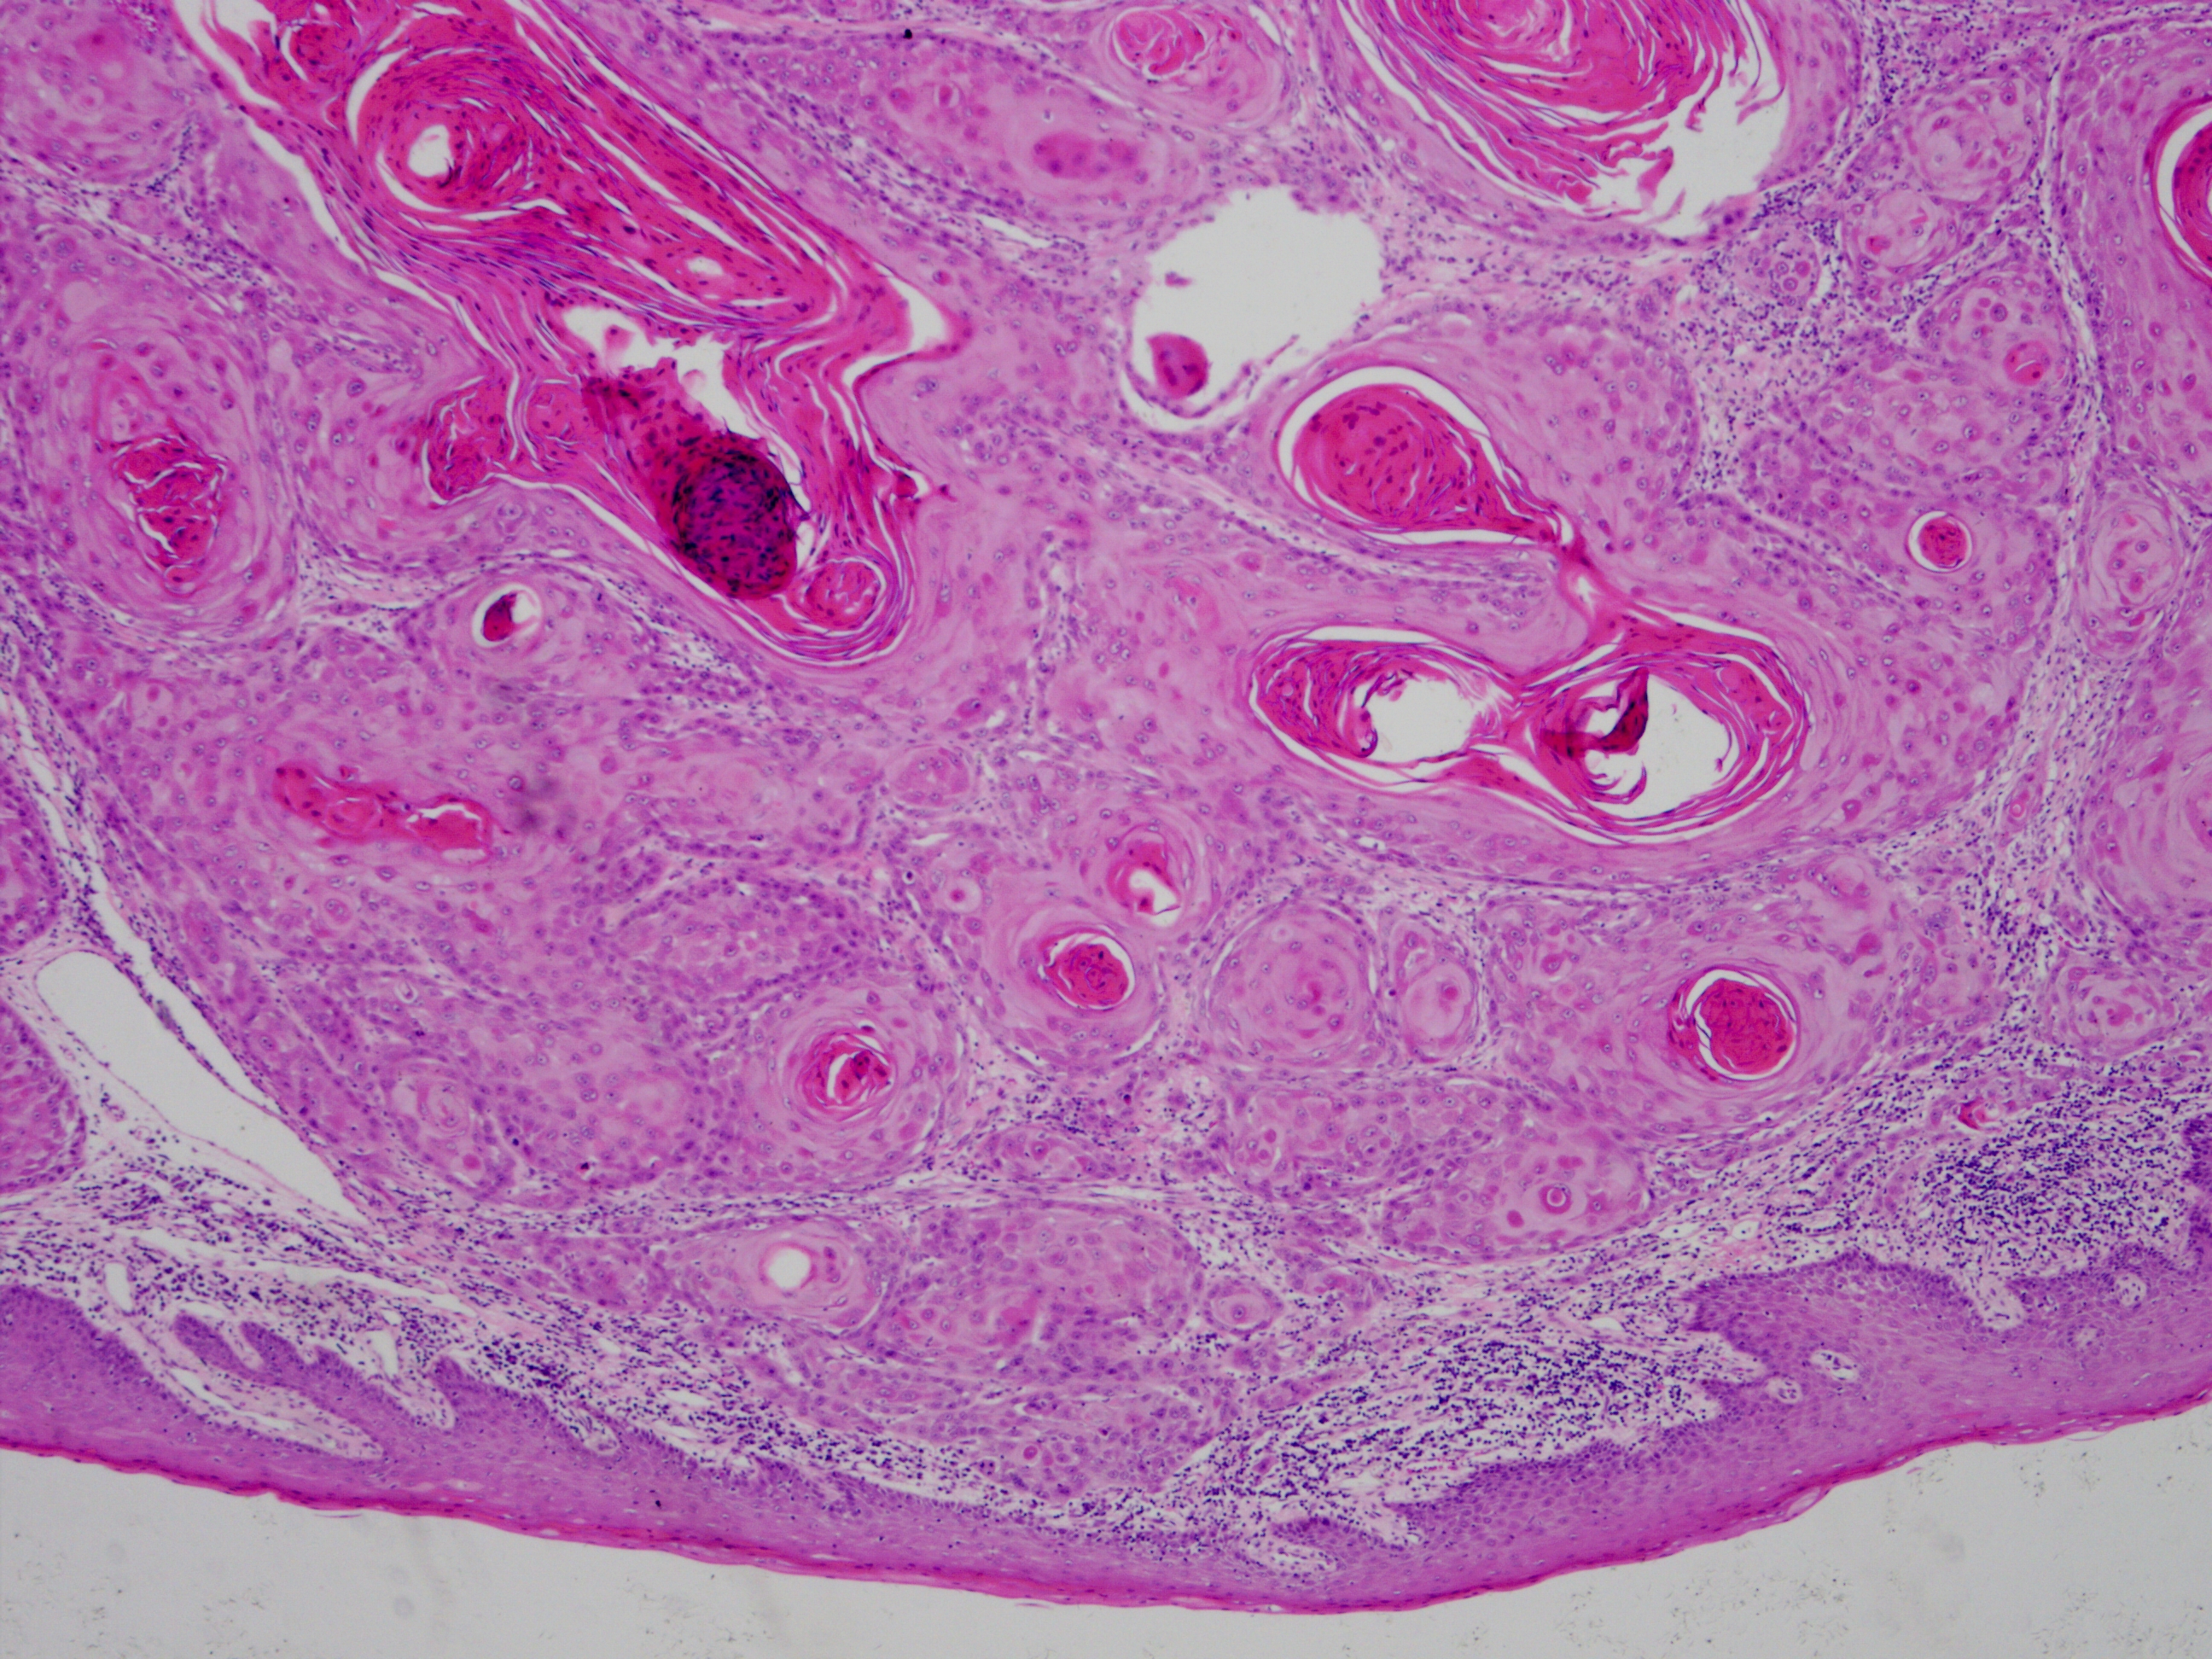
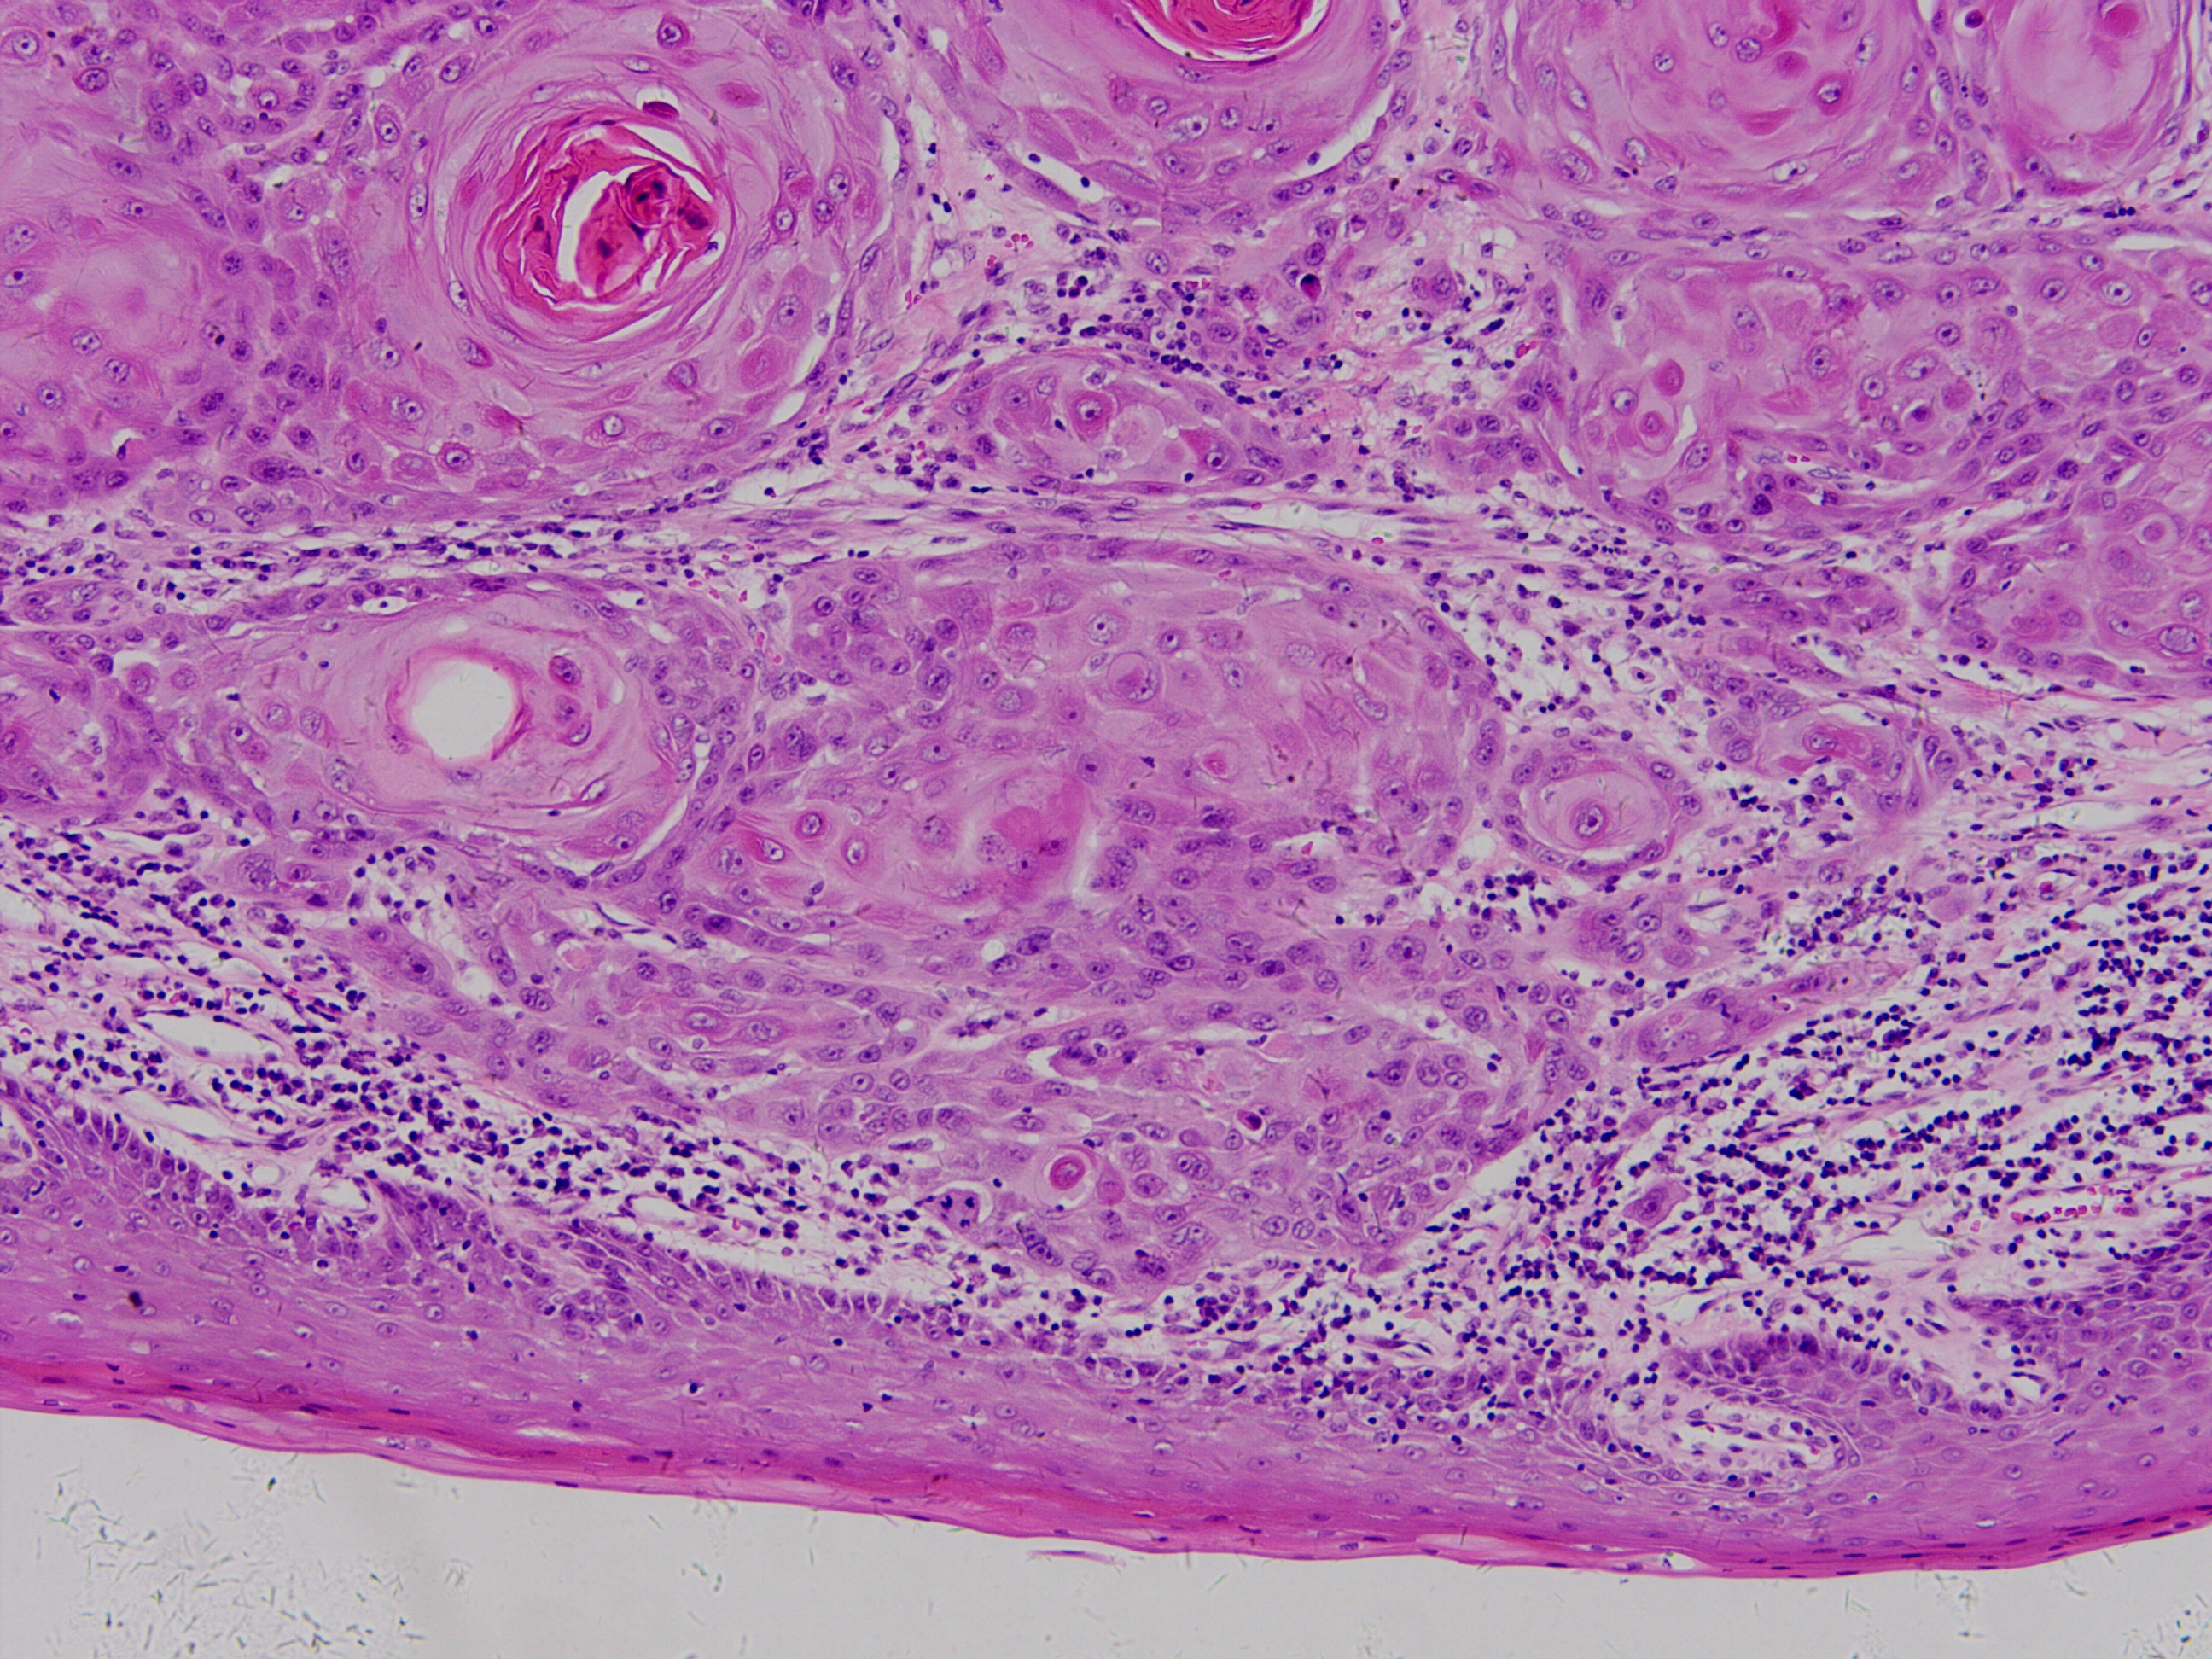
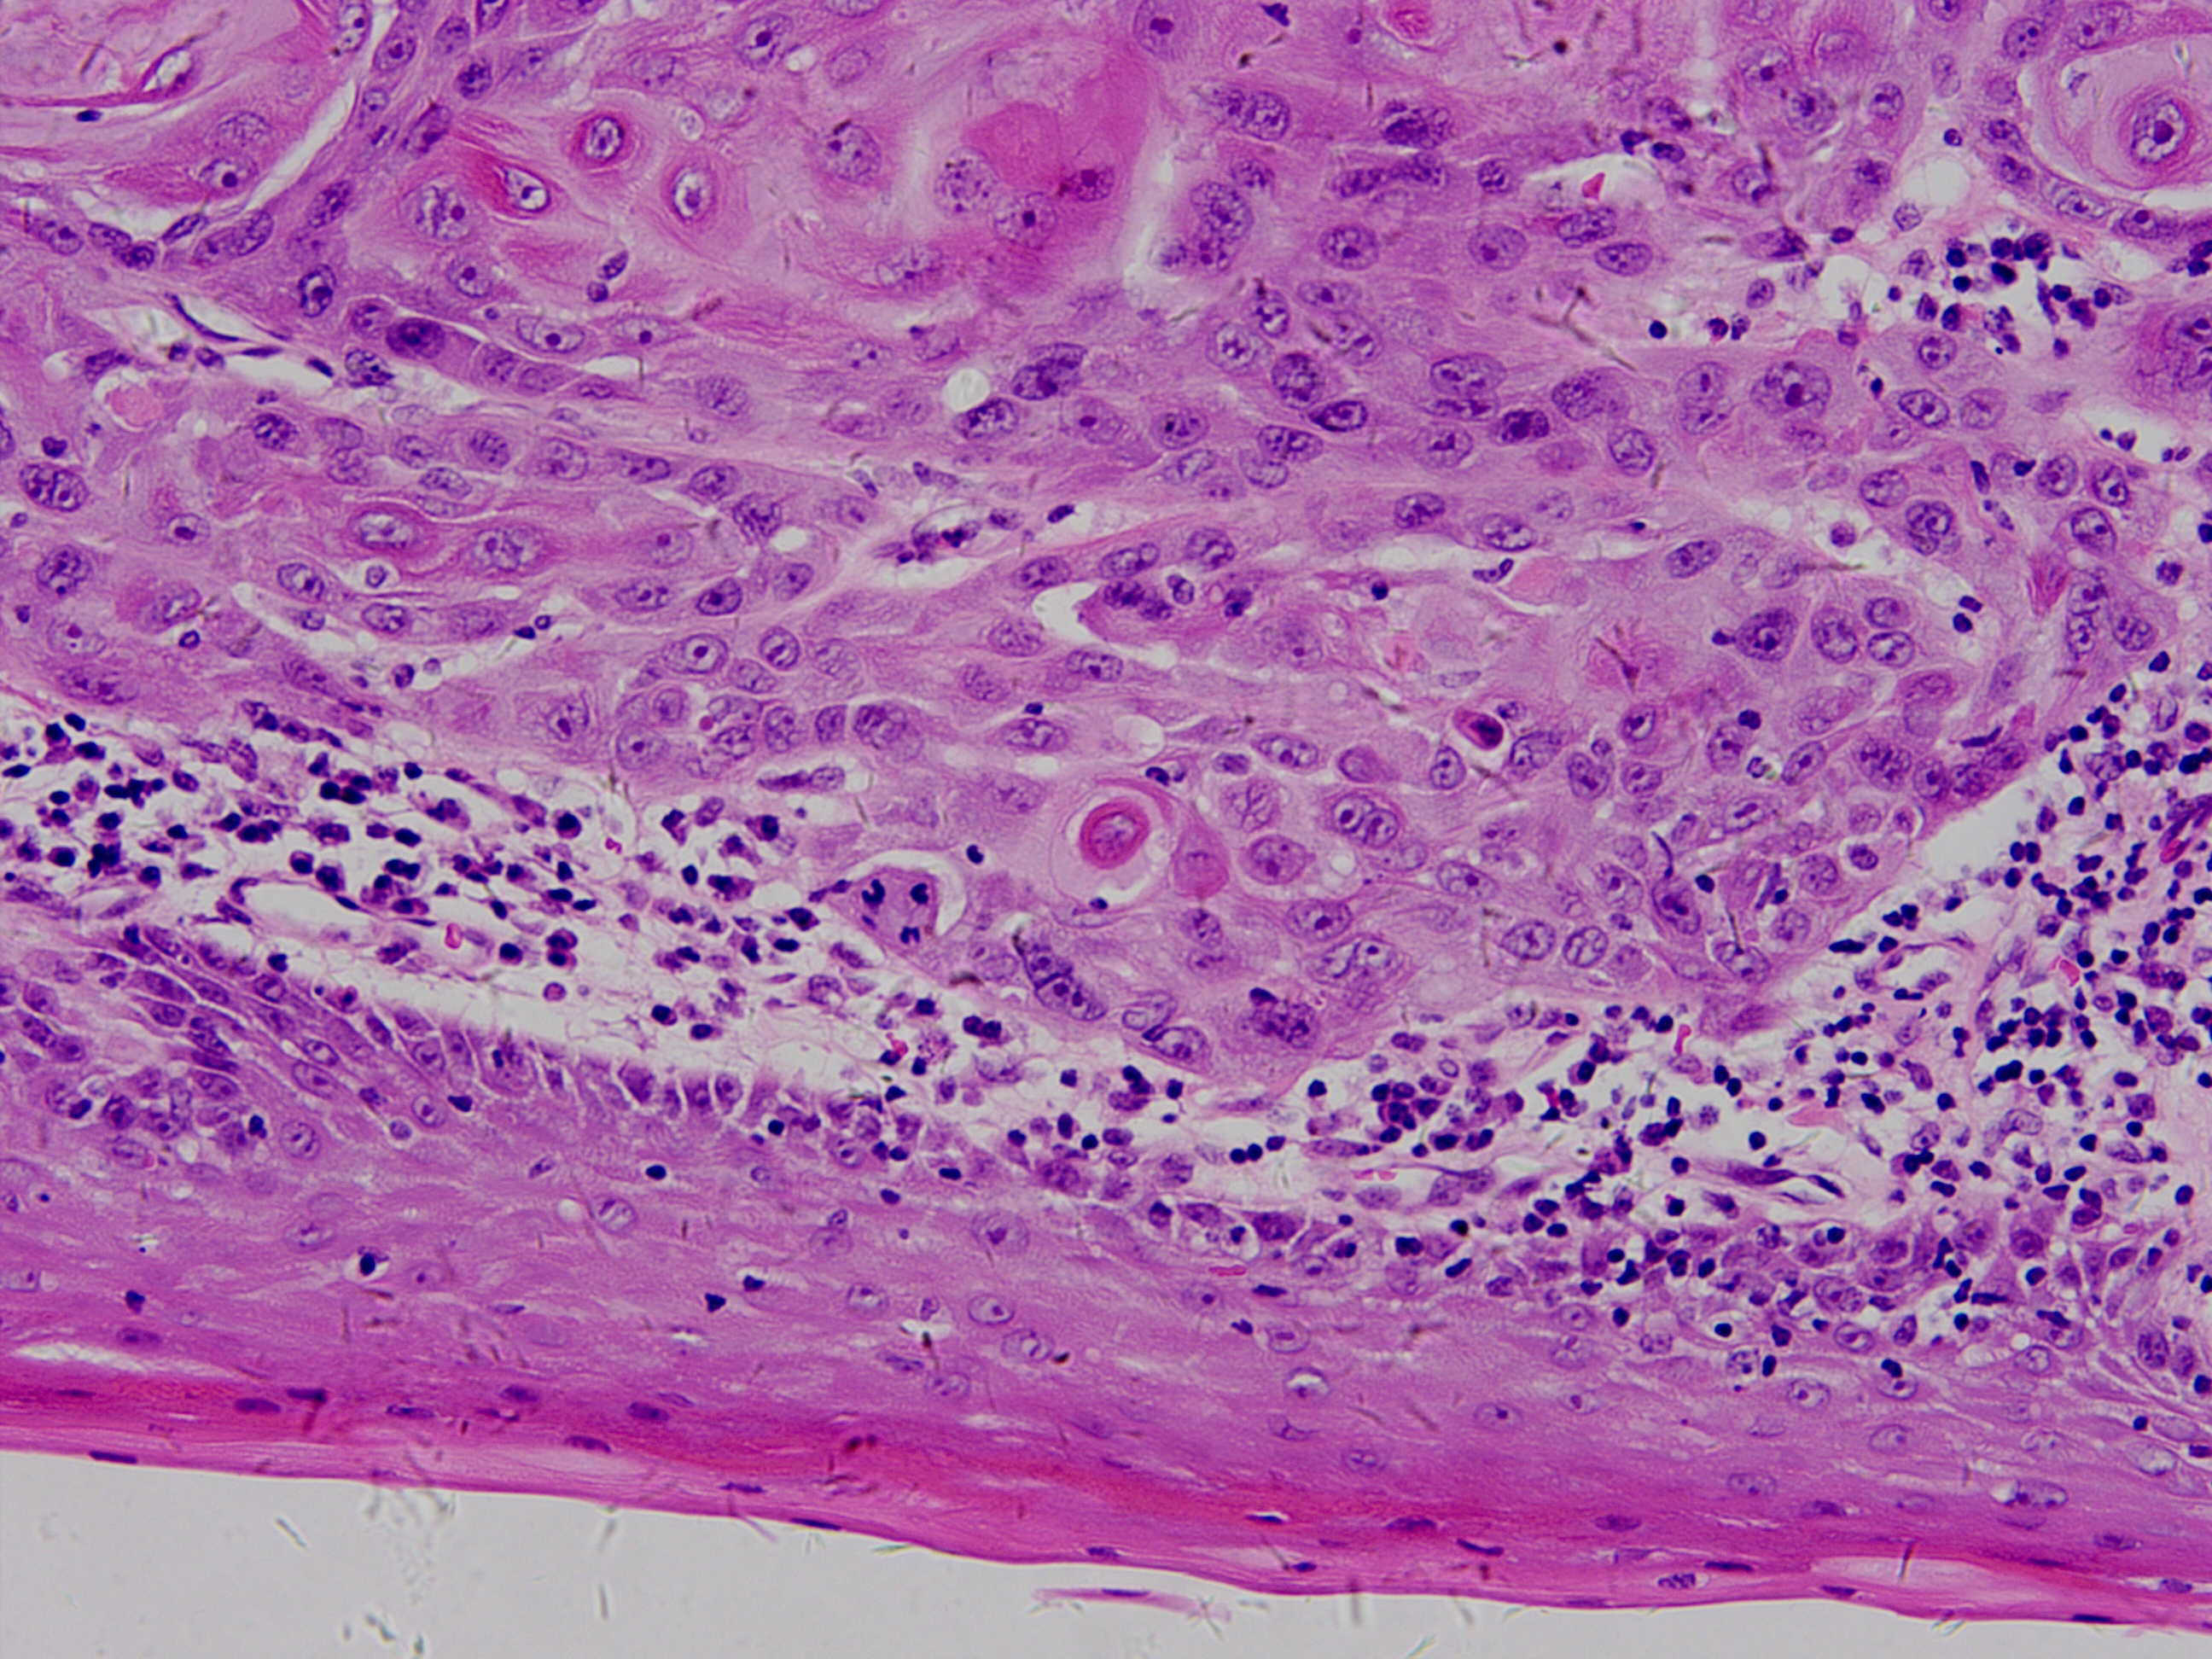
Paraffin section from the tongue, H&E: three microscope photos from the tumor using 4x, 10x and 20x objectives, in that order.
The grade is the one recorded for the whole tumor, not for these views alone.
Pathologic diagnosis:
Oral squamous cell carcinoma, moderately differentiated.